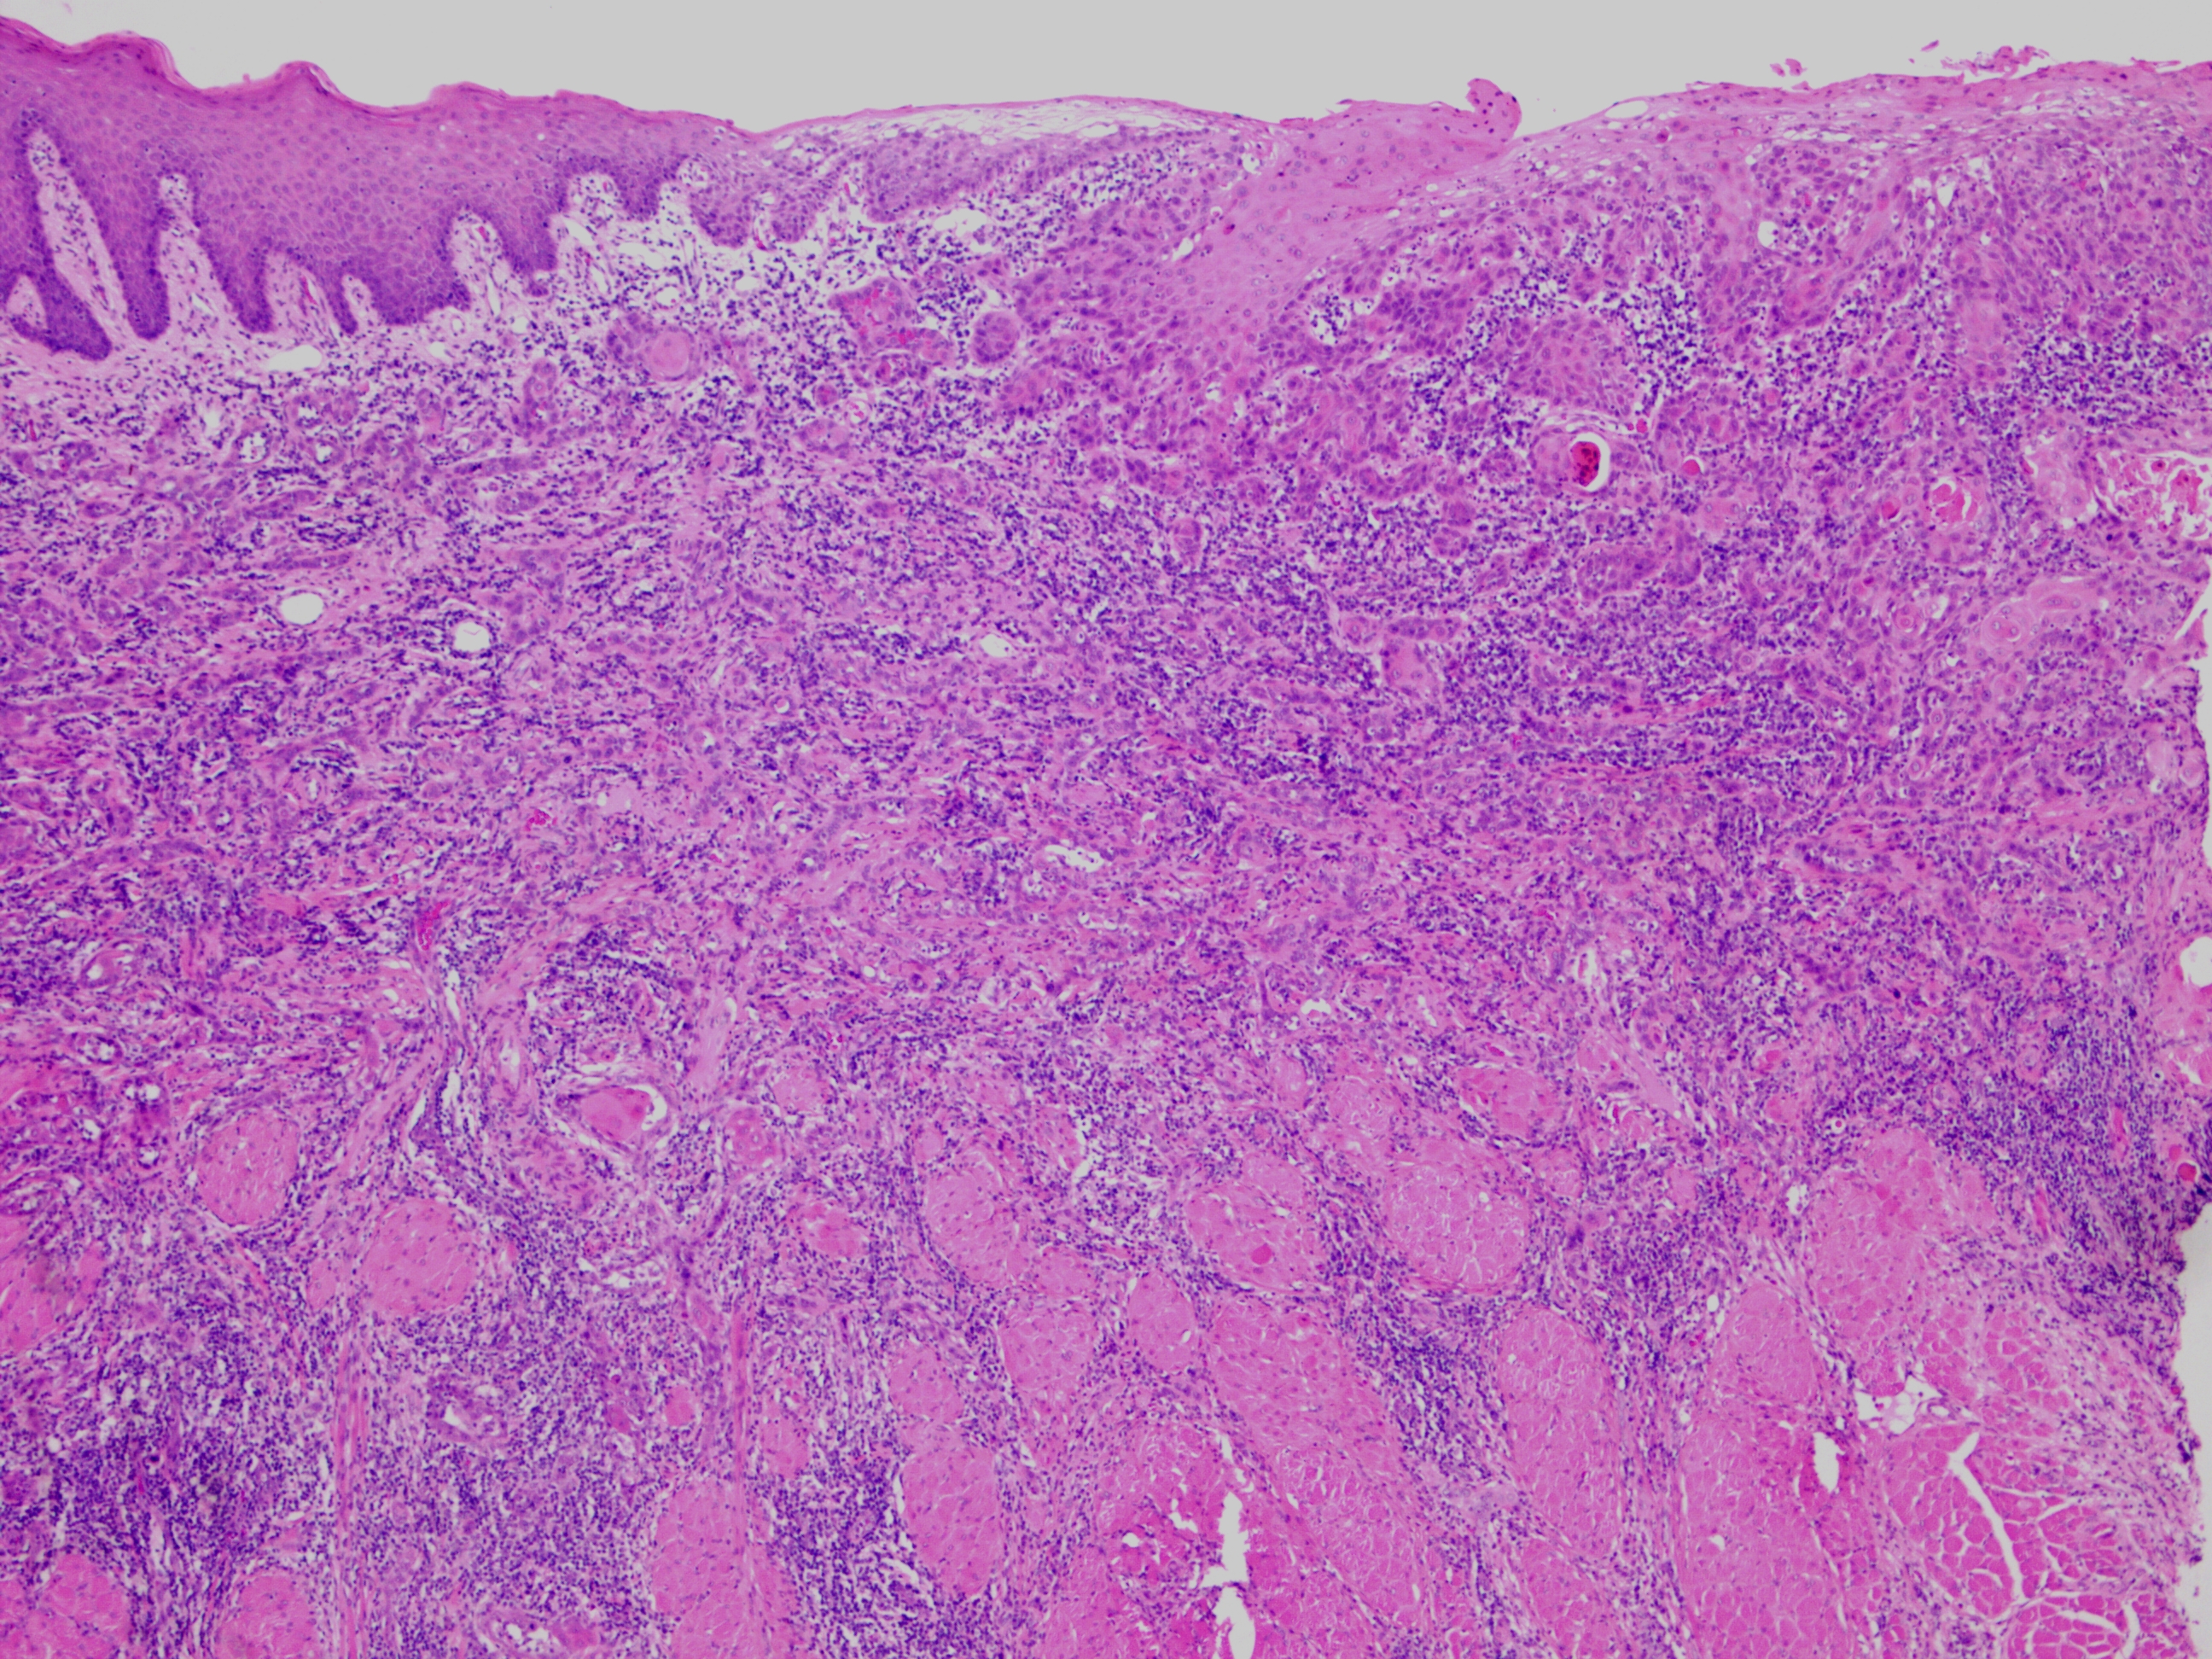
Figure 1. H&E, original magnification x40.
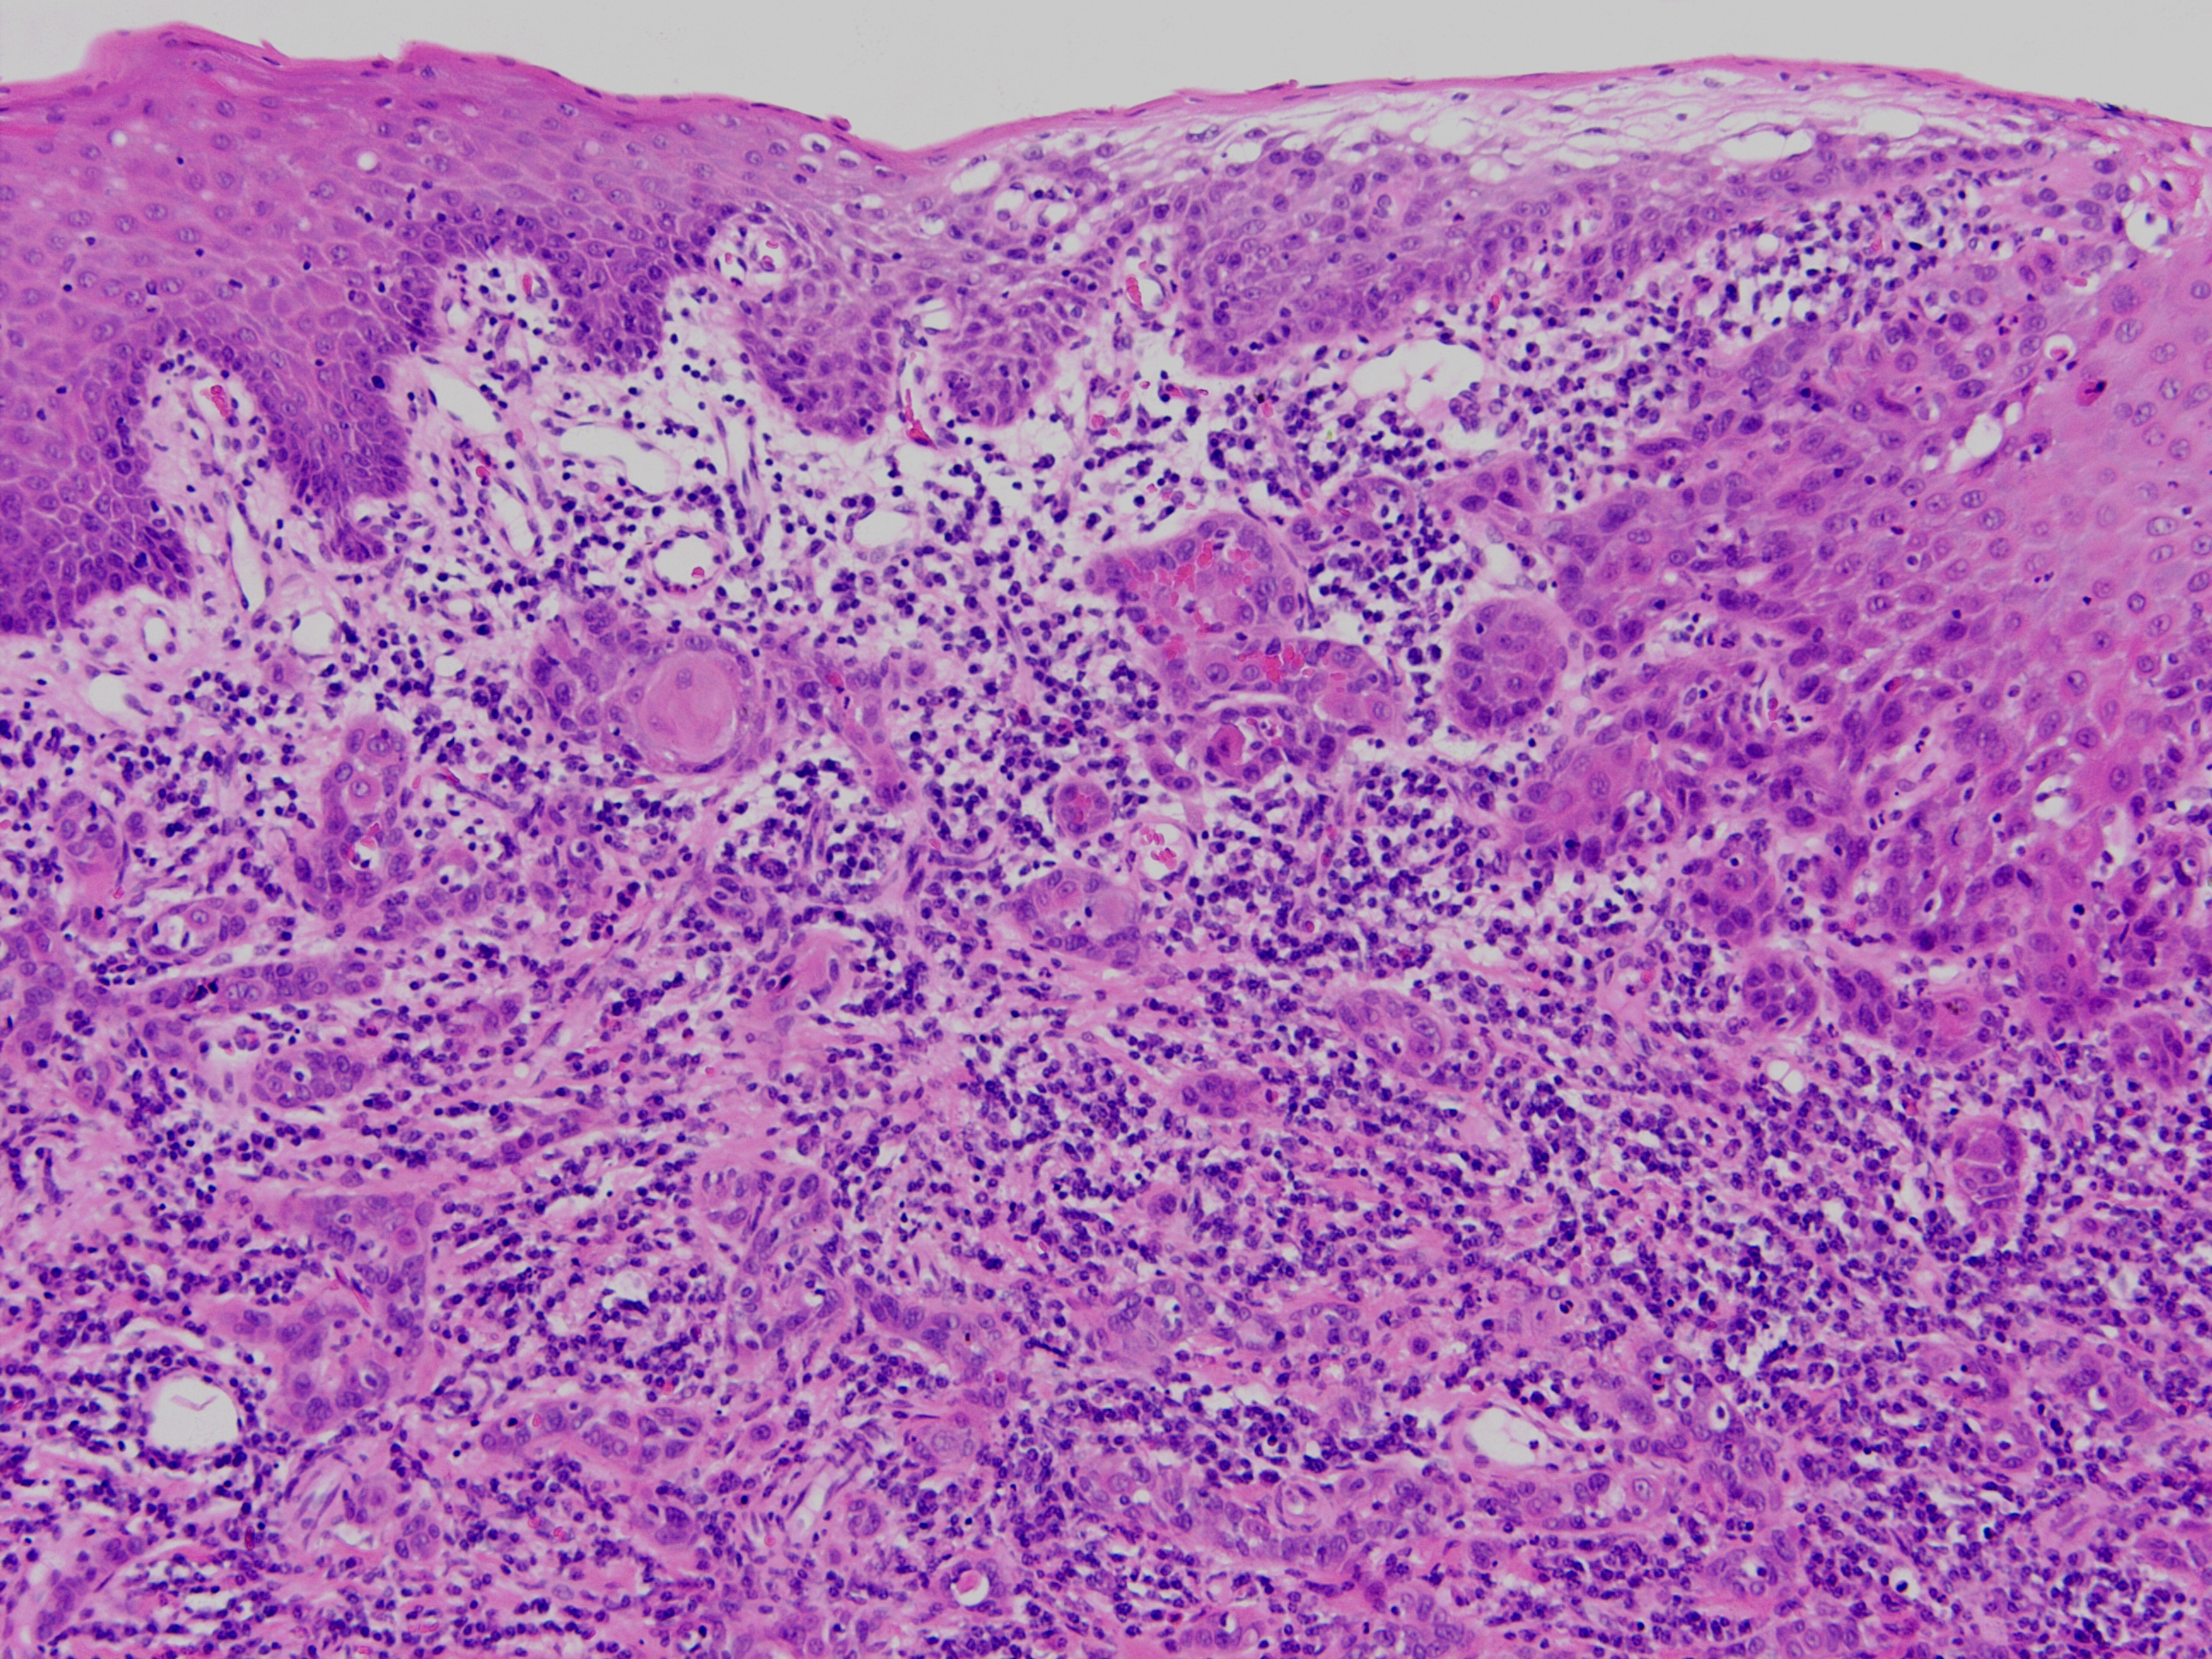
Figure 2. H&E, original magnification x100.
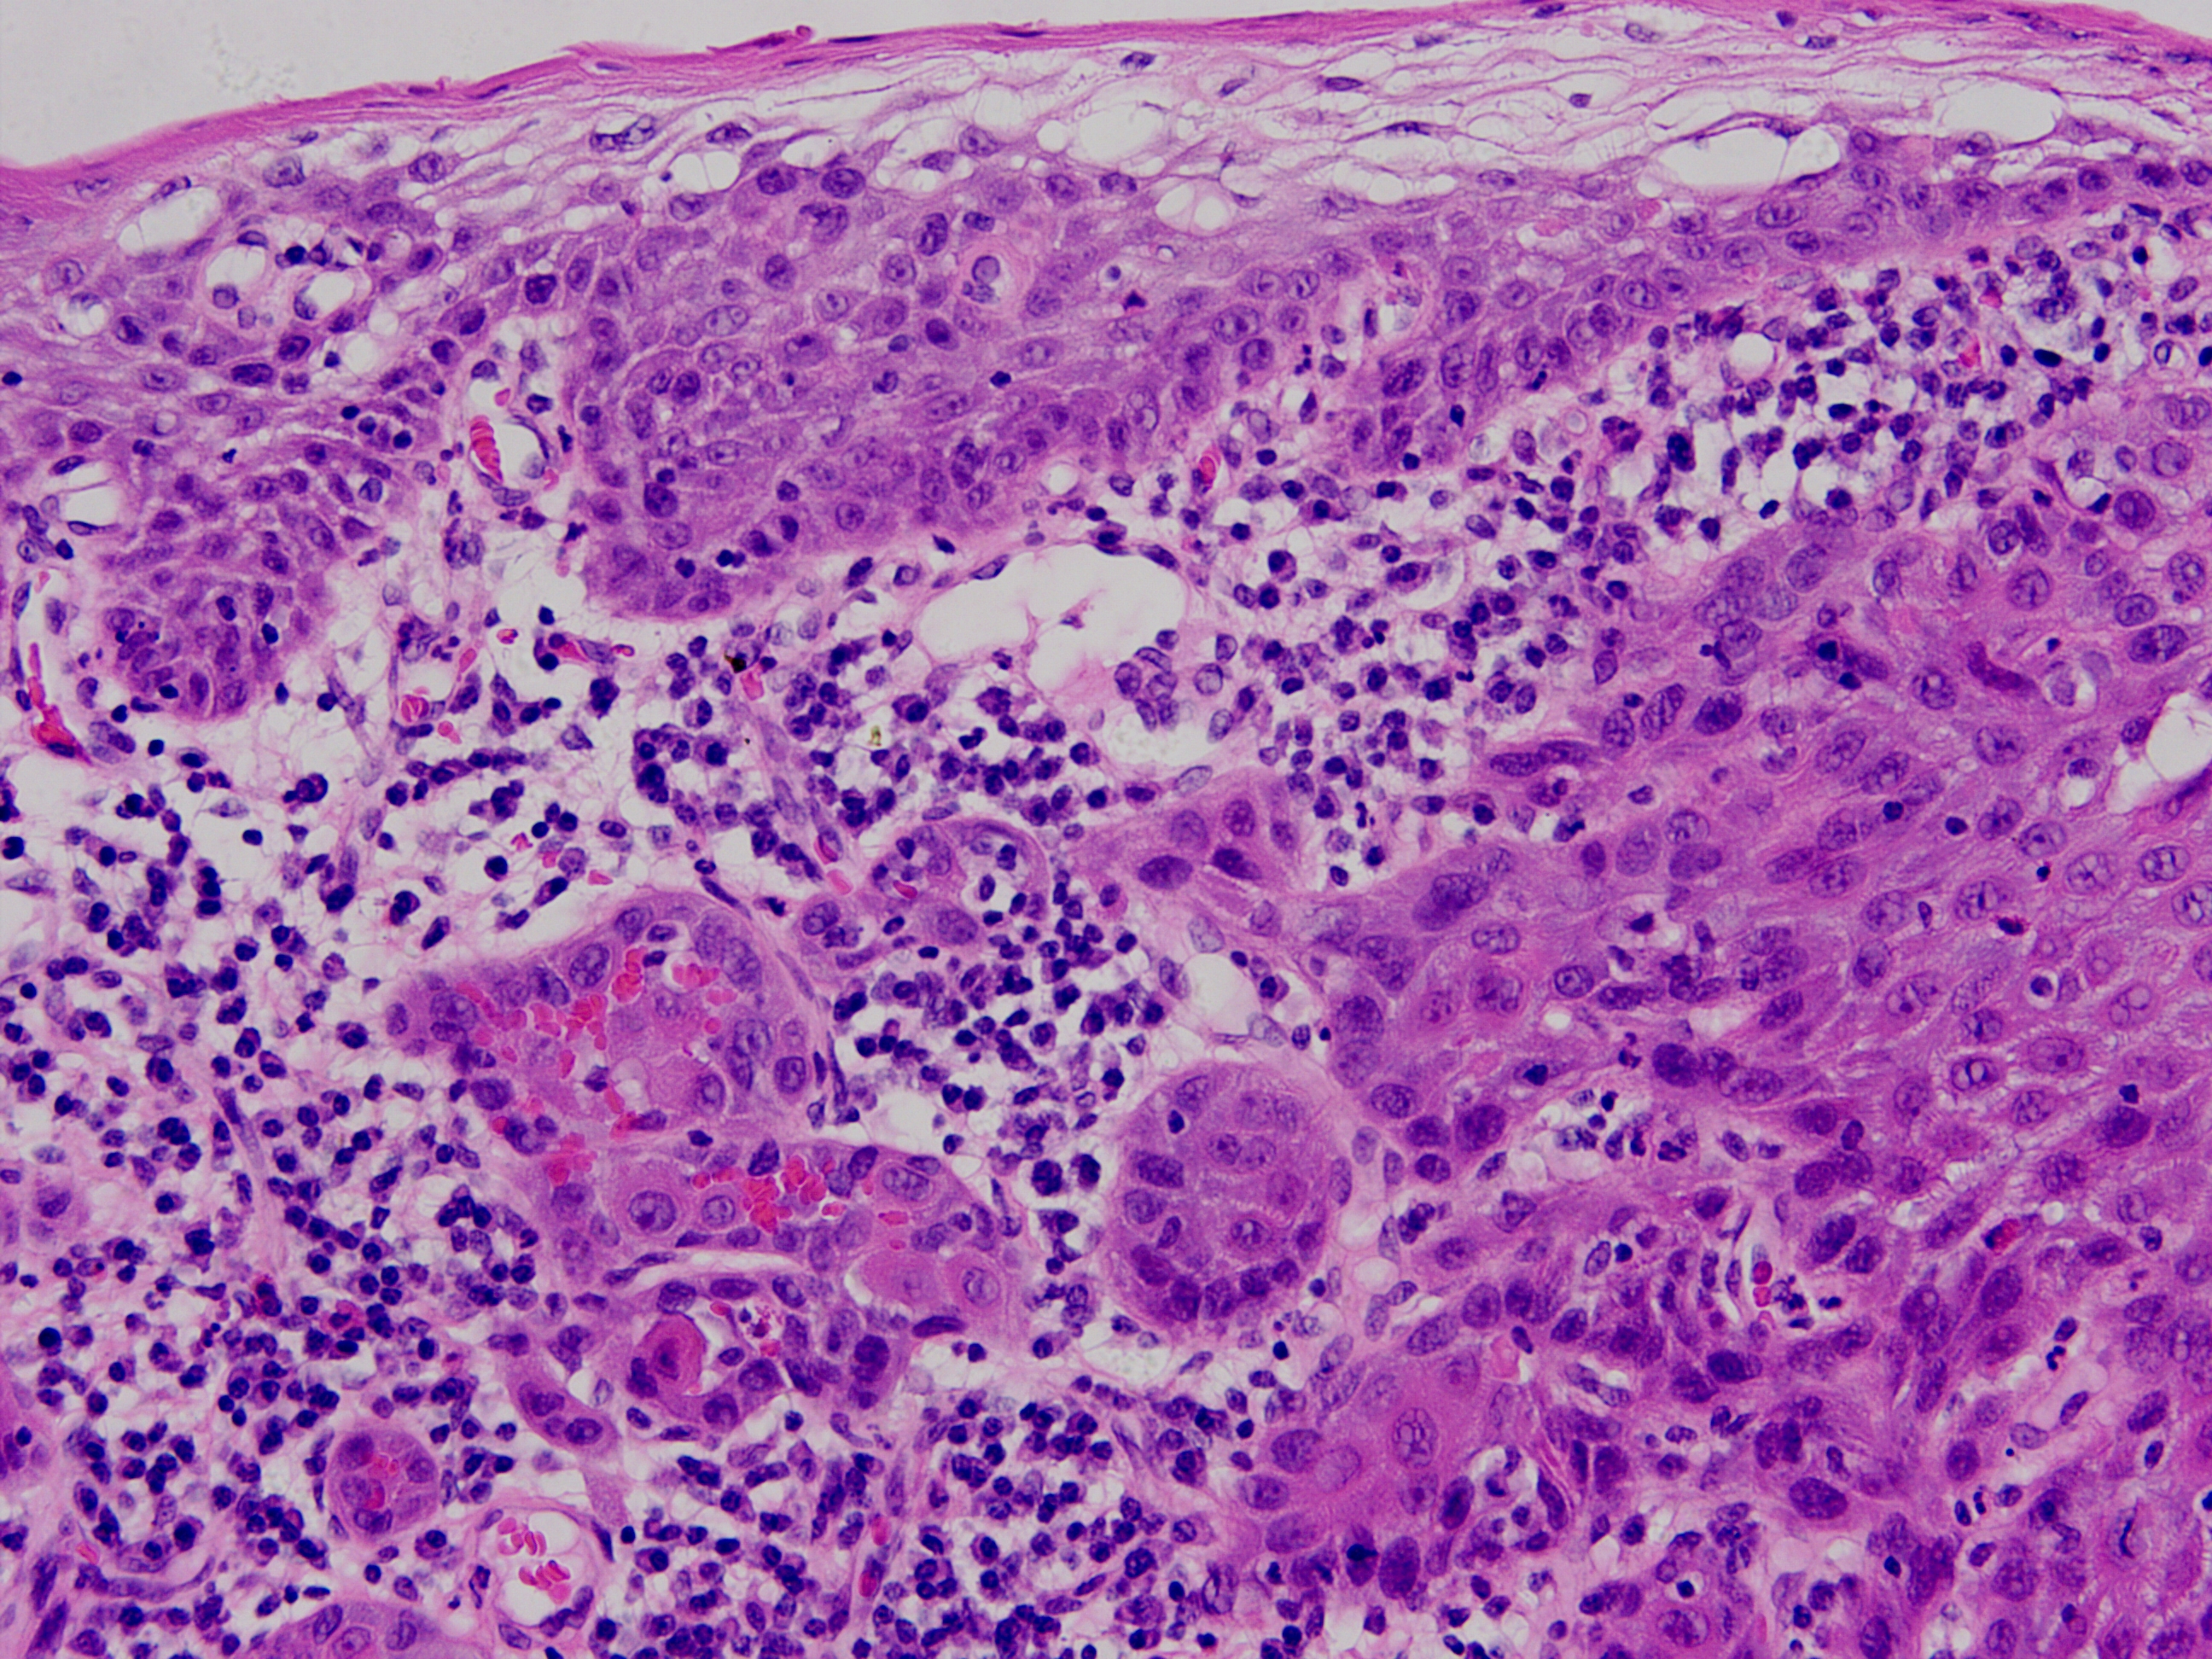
Figure 3. H&E, original magnification x200.
Light microscopy, hematoxylin and eosin stain, tissue from the tongue. In view is the lesion.
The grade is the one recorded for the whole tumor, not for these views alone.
The recorded diagnosis is squamous cell carcinoma (SCC), moderately differentiated.